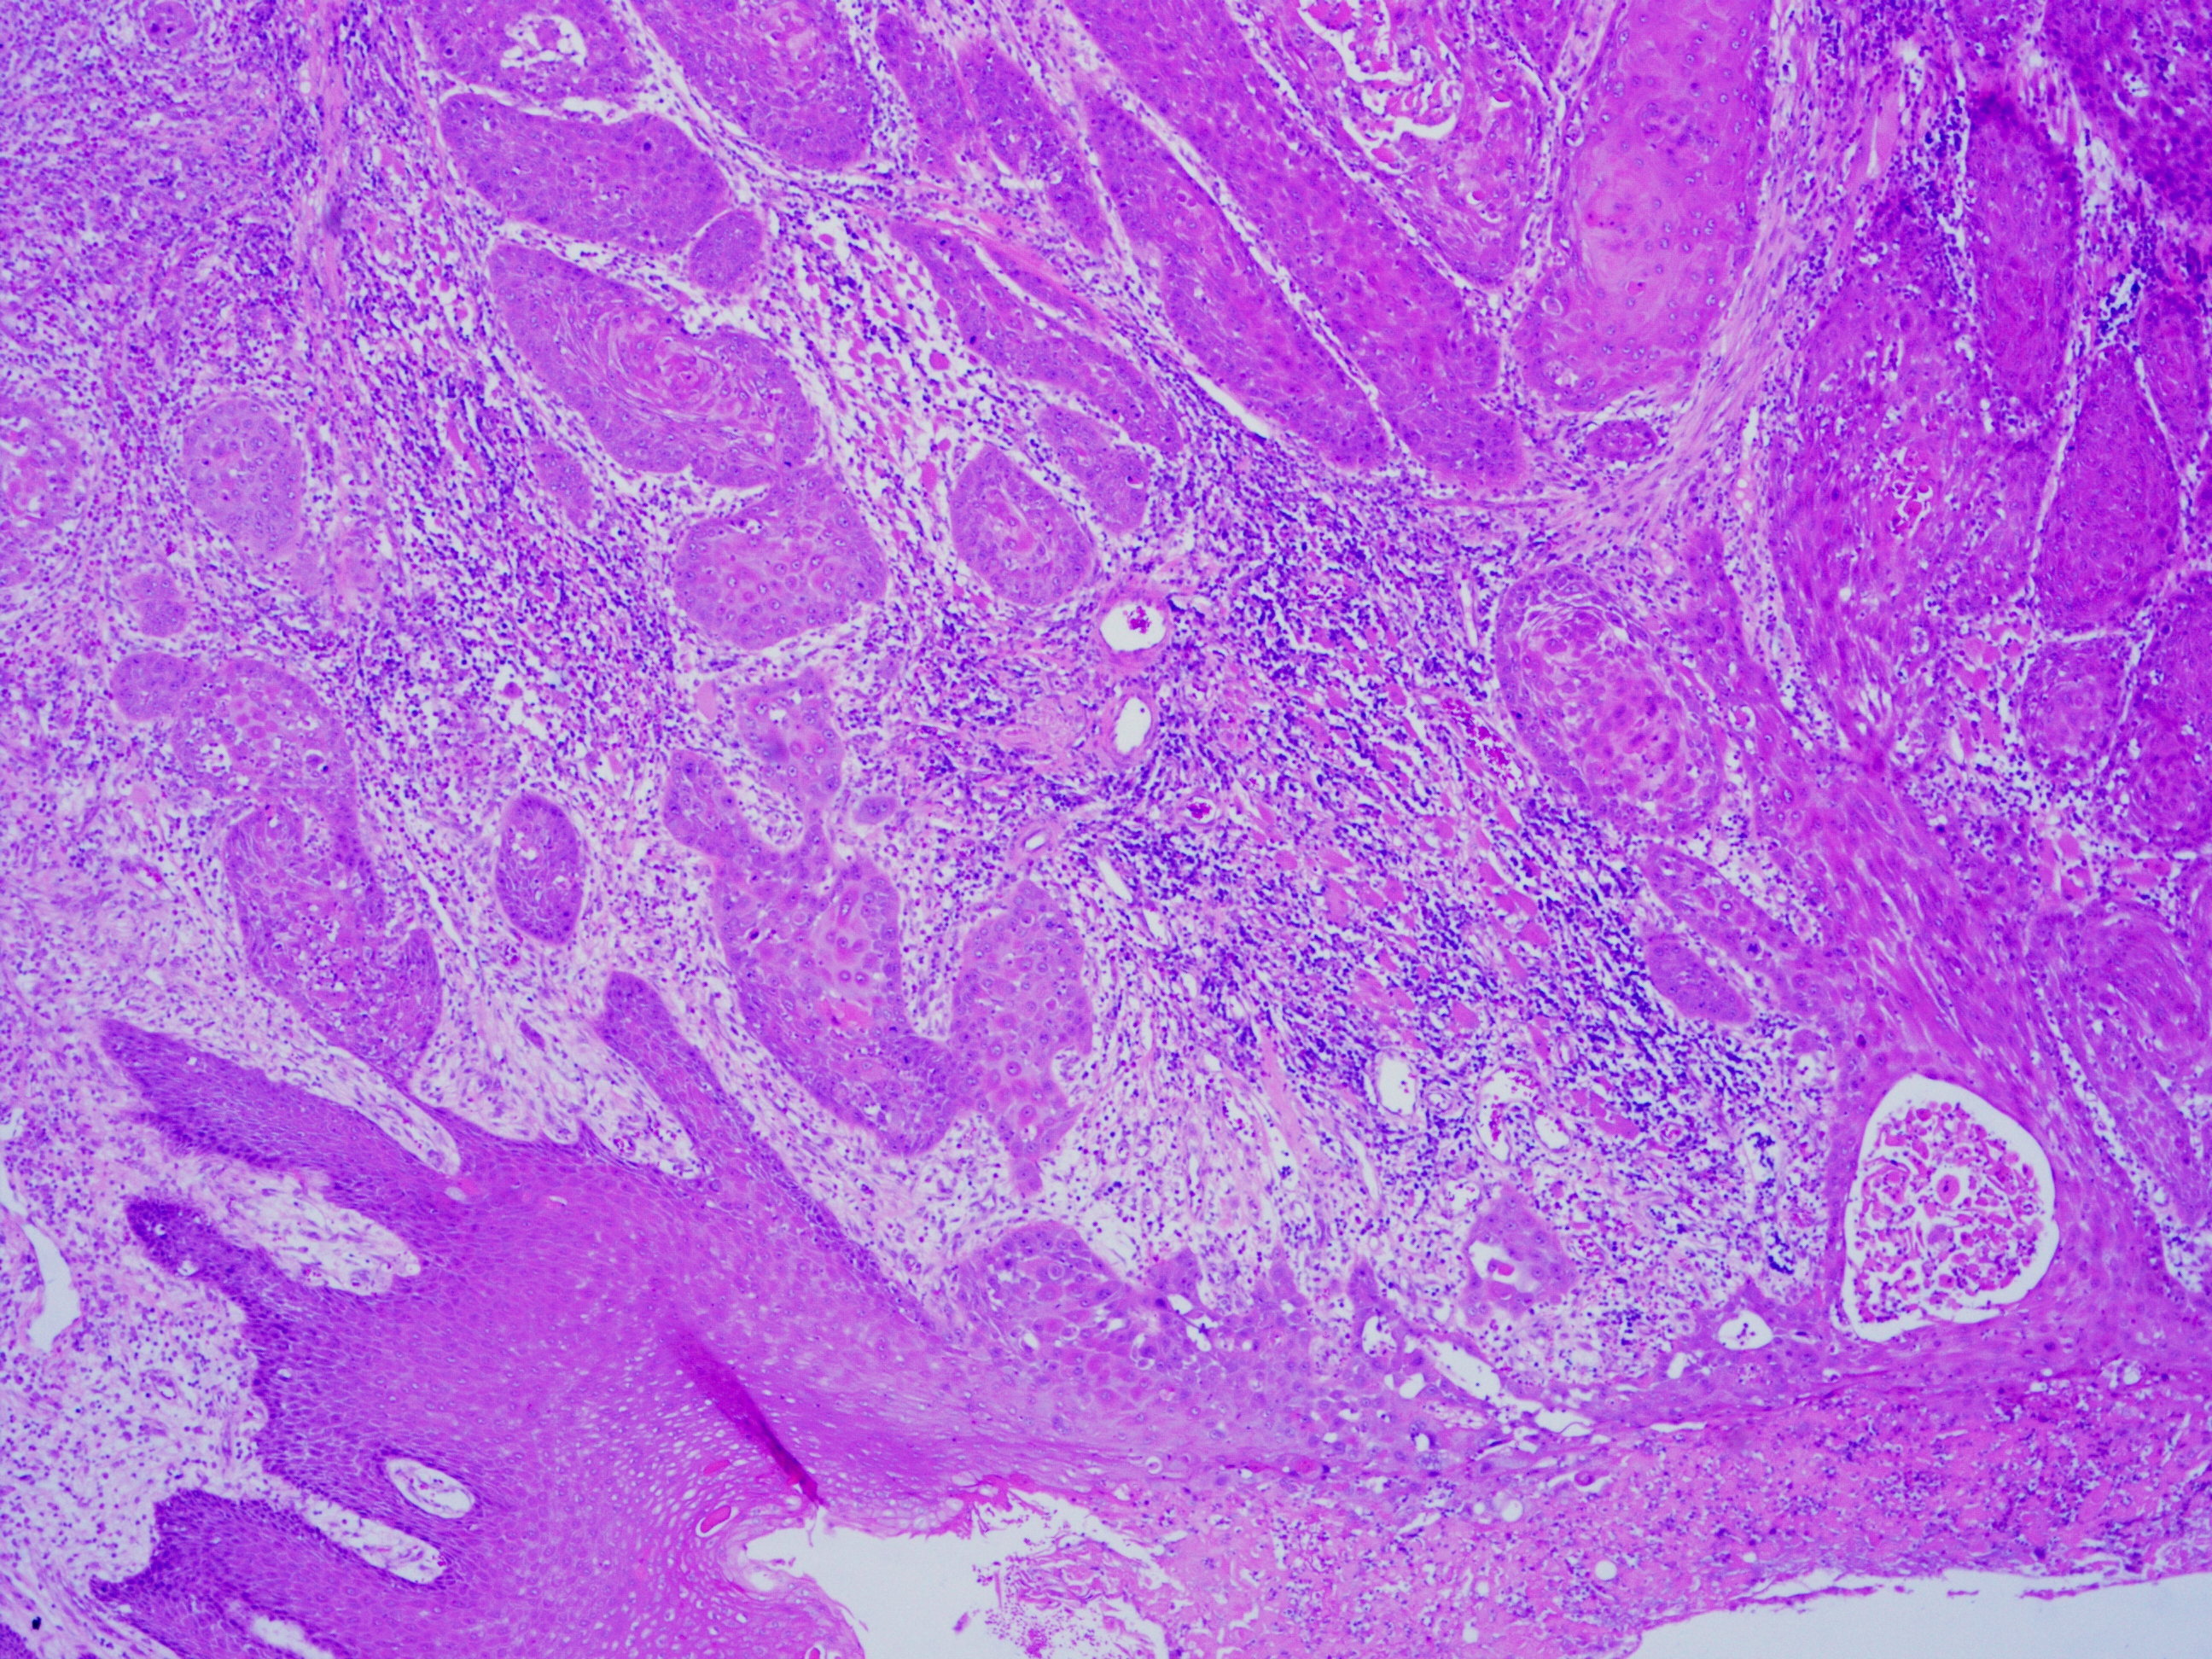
Image 1: H&E stain, original magnification x40.
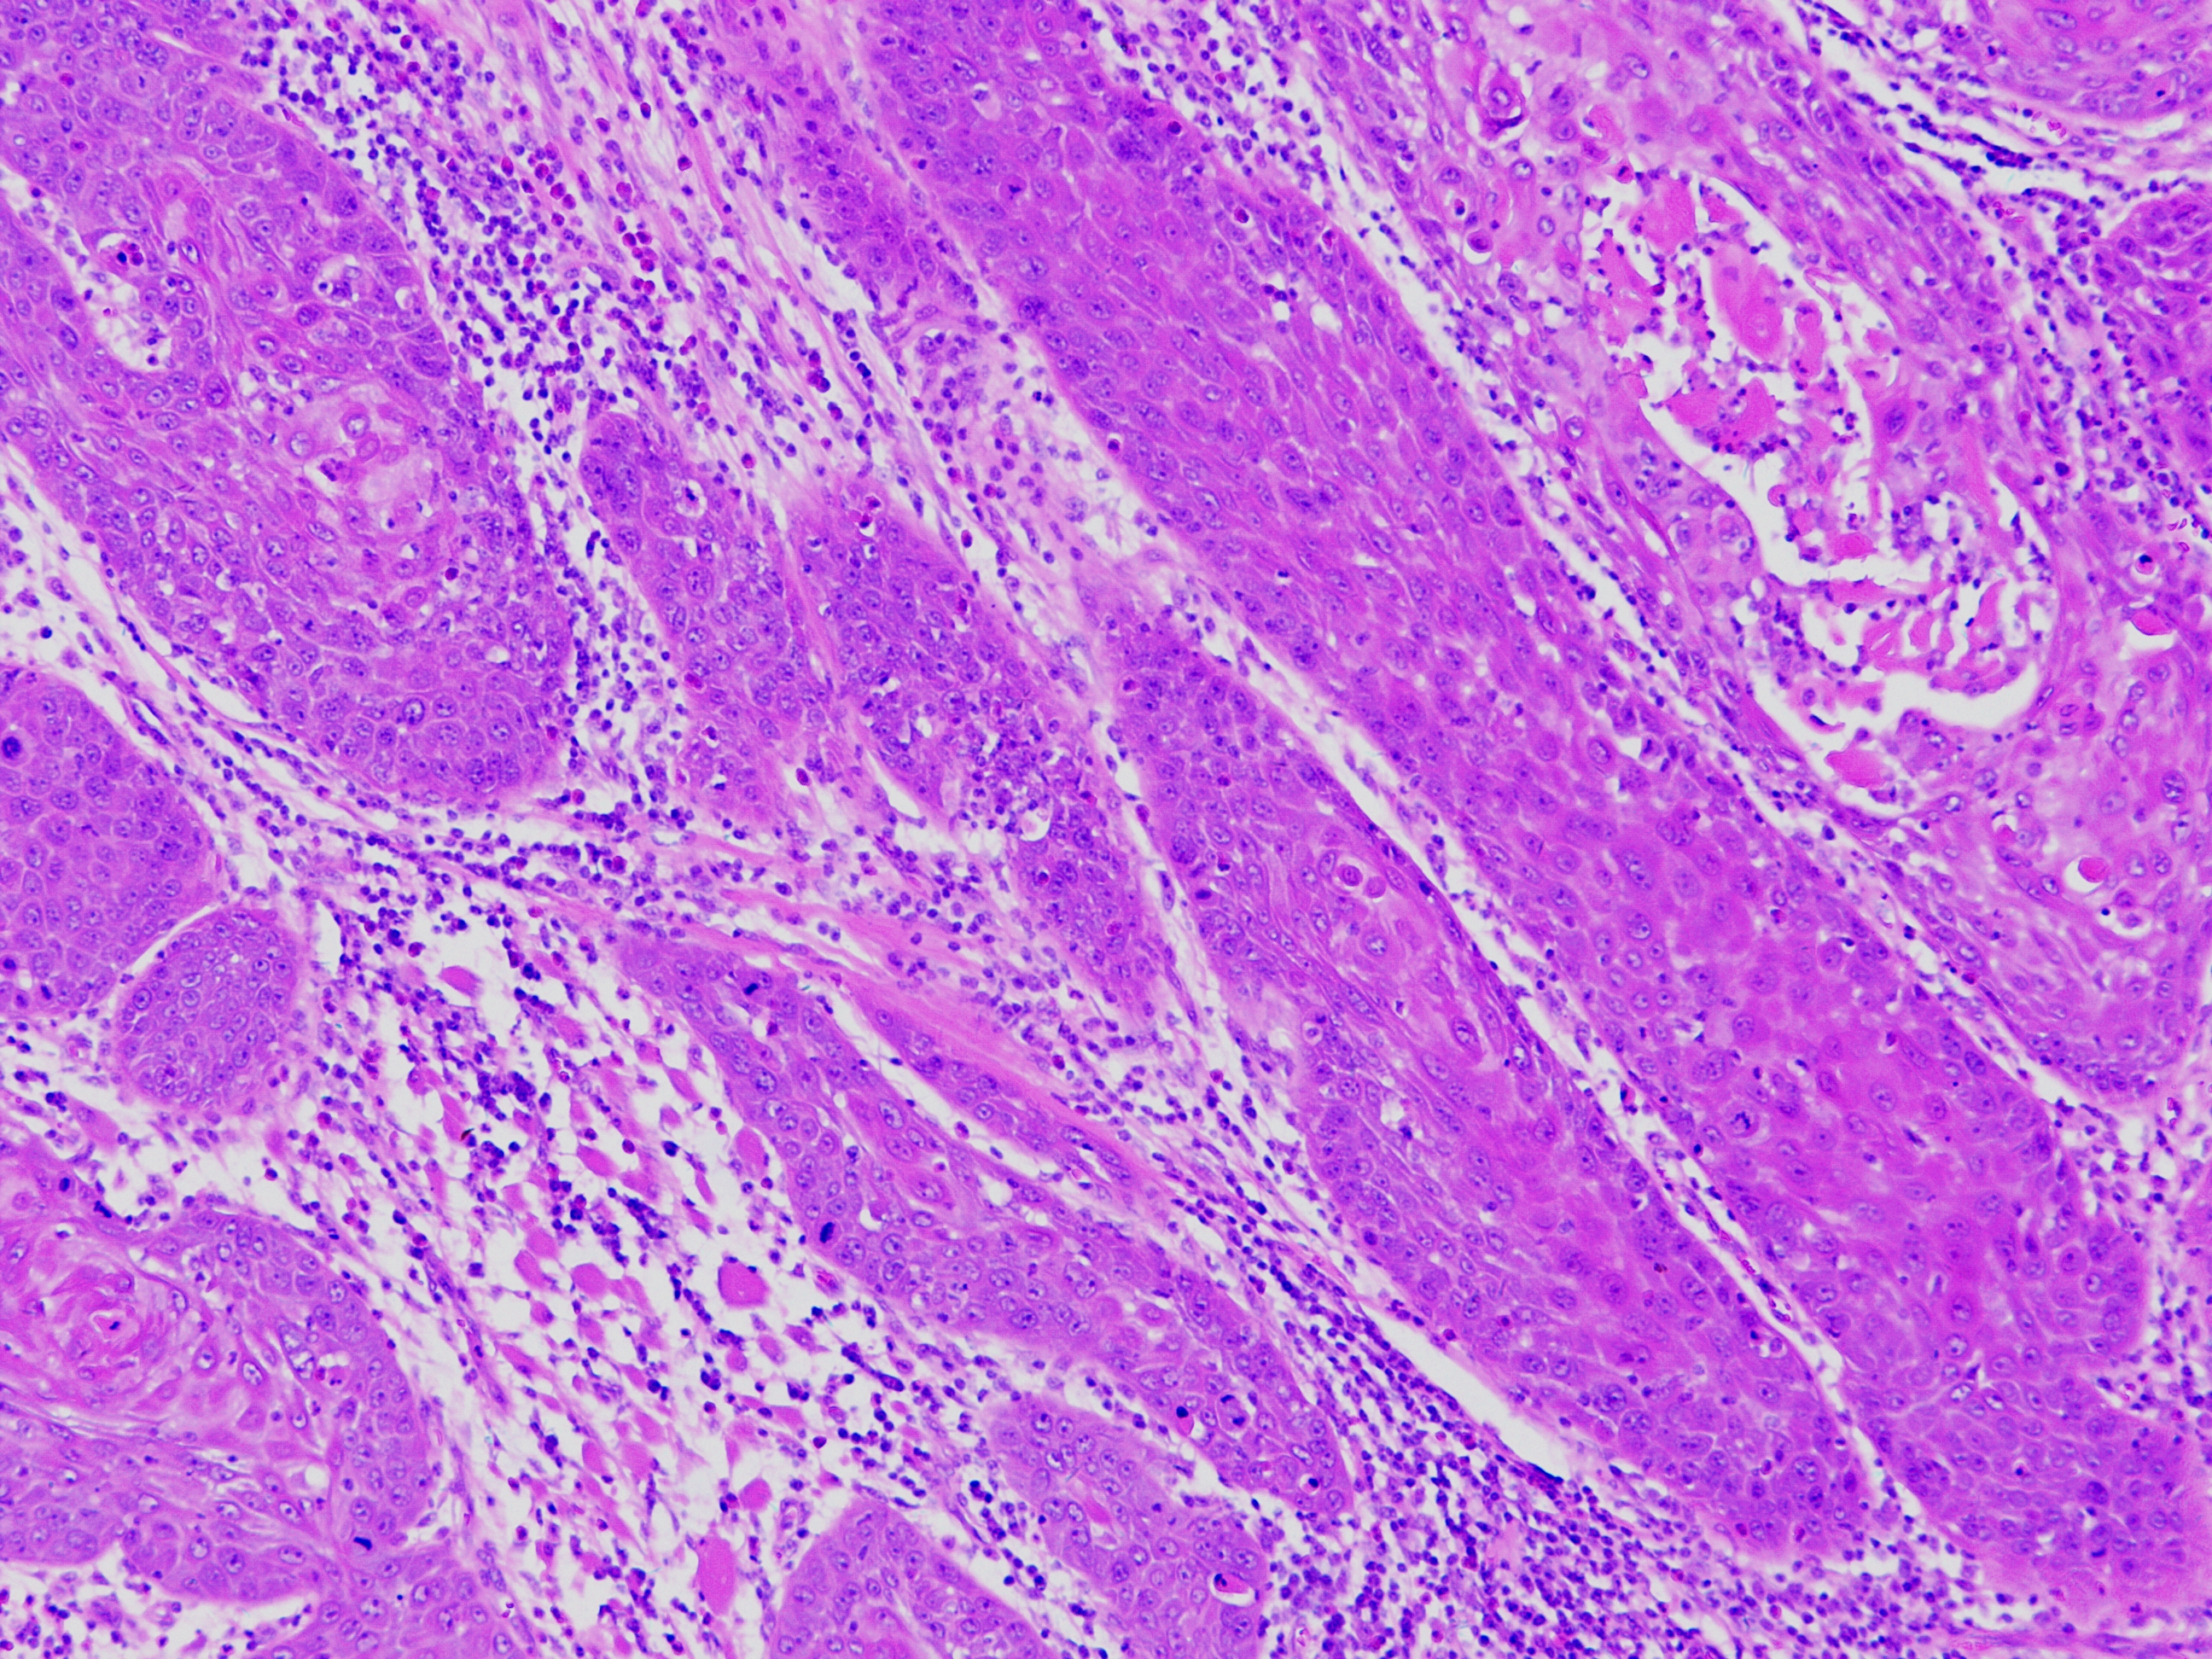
Image 2: H&E stain, original magnification x100.
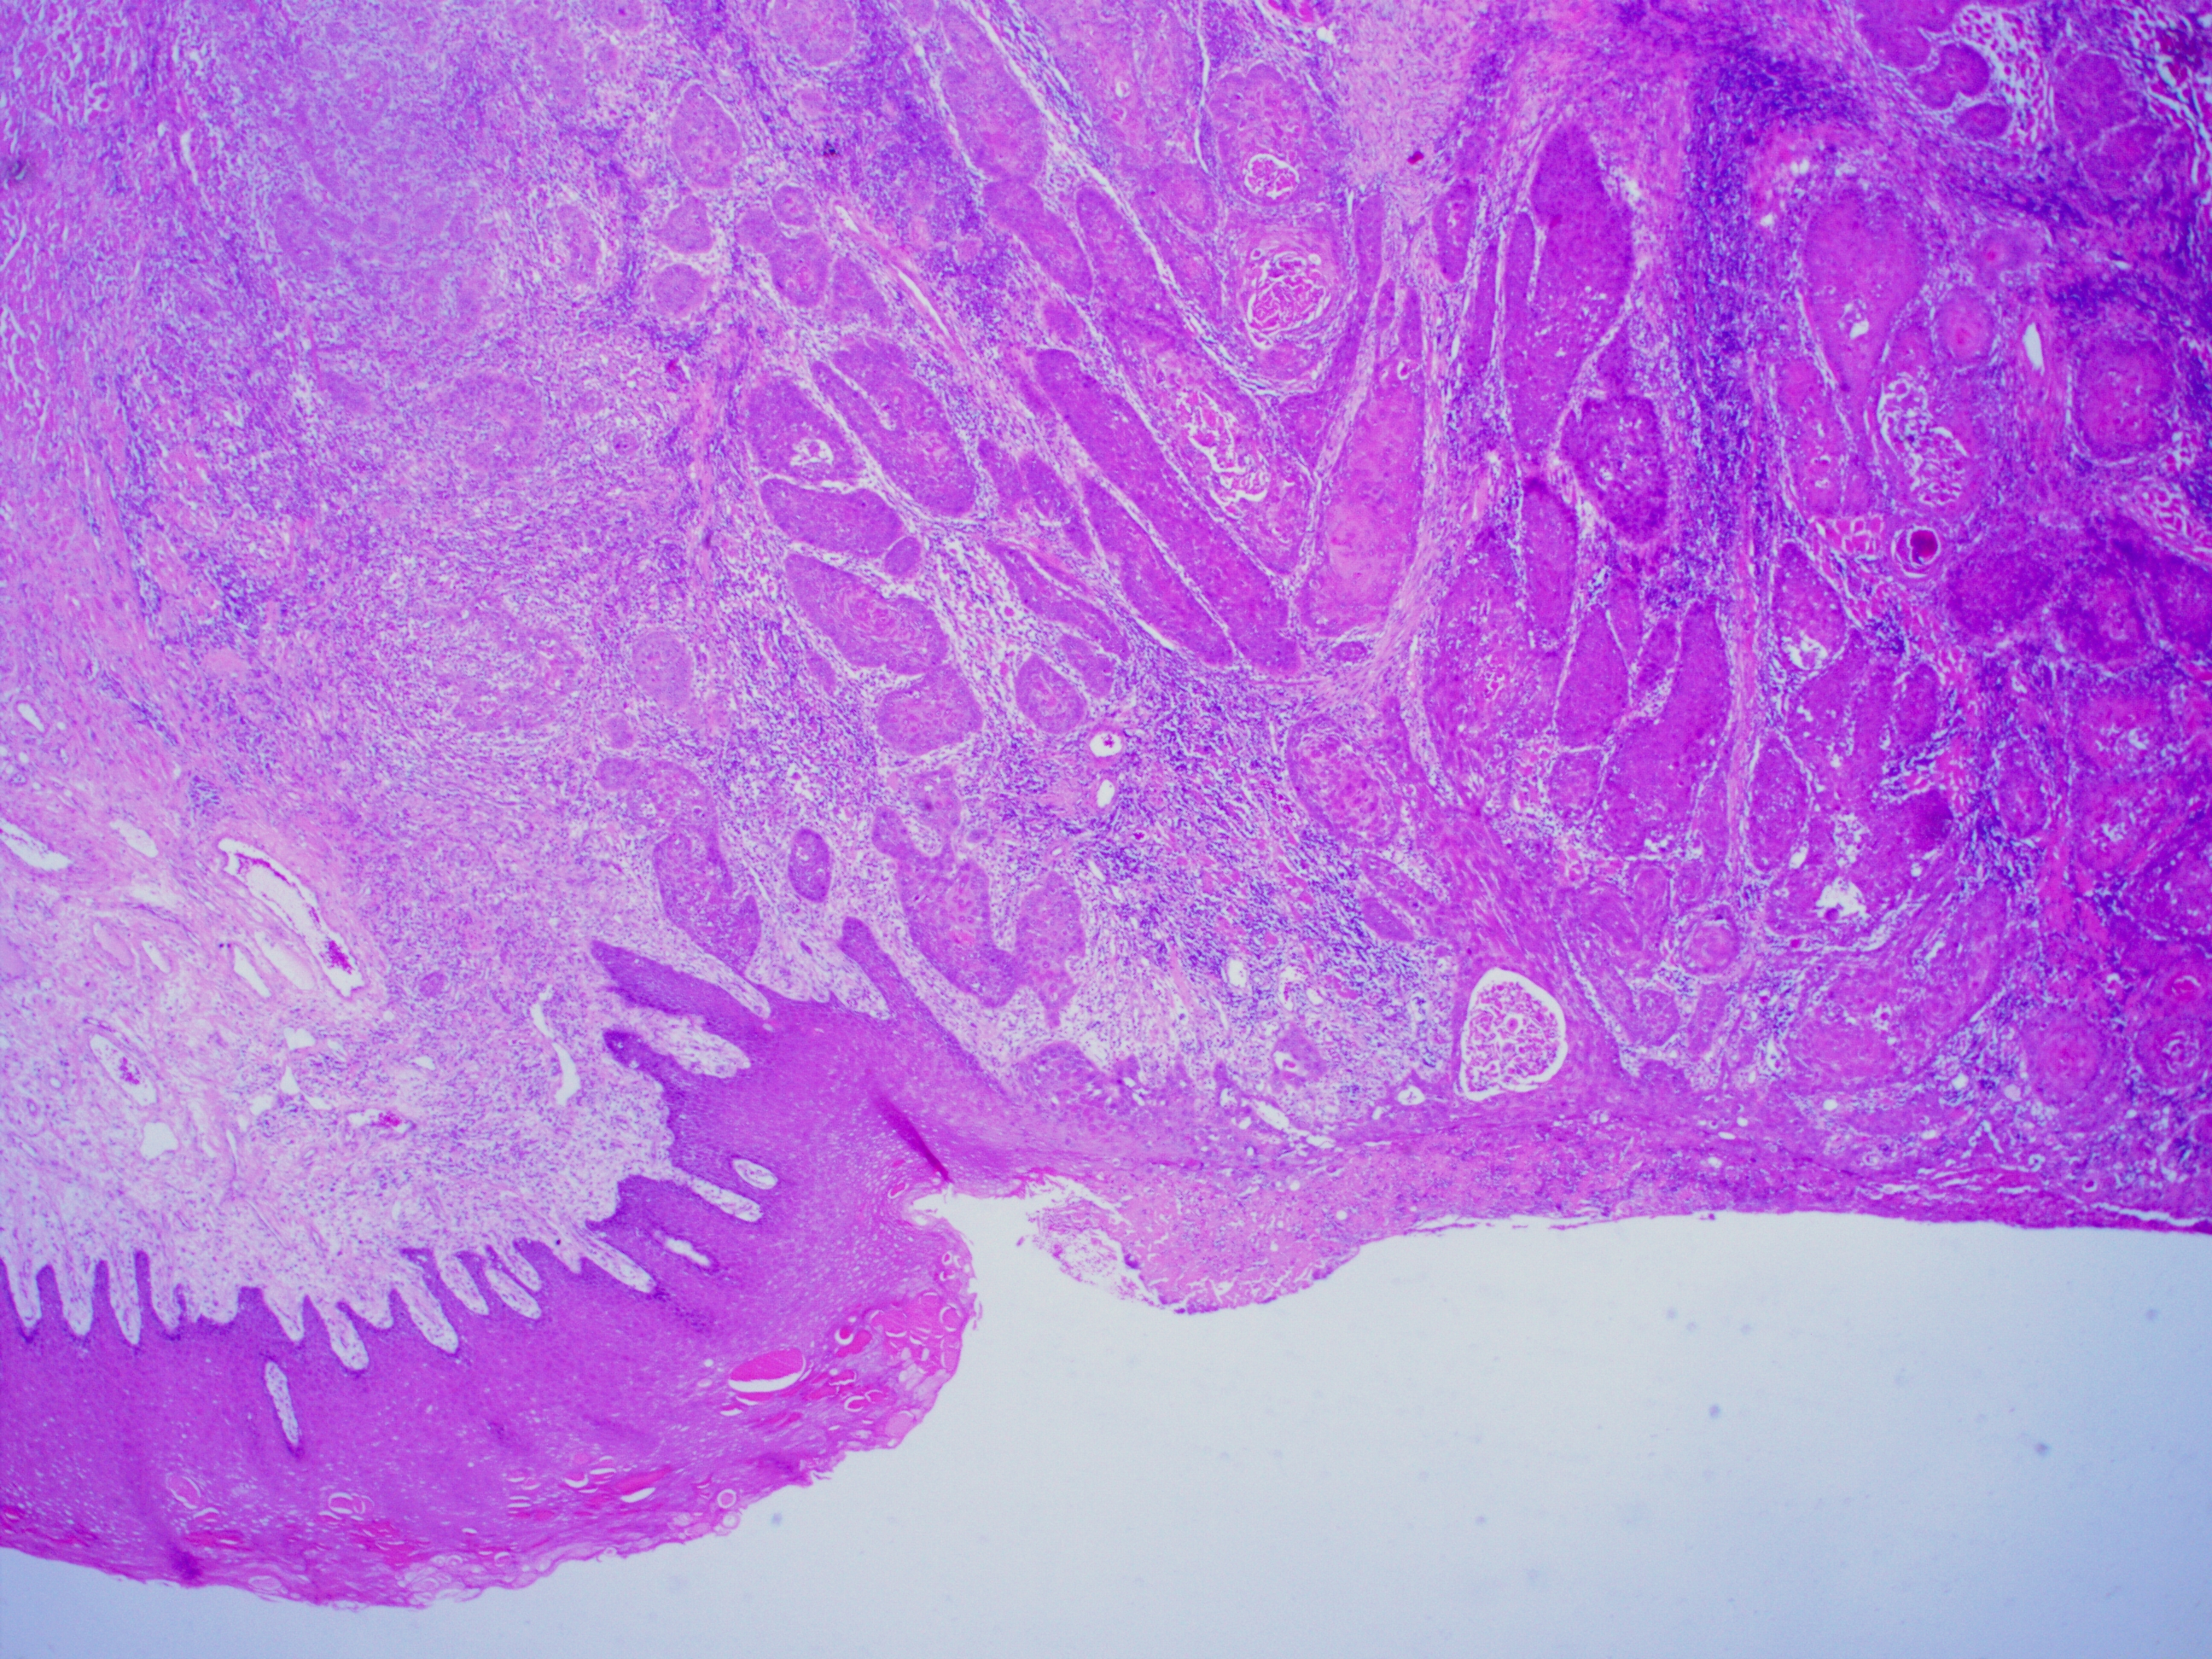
Image 3: H&E stain, original magnification x20.
H&E-stained tissue from a patient who had surgery for a lesion of the tongue. The photos show the lesion.
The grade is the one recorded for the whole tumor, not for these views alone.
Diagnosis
Oral squamous cell carcinoma, well differentiated.